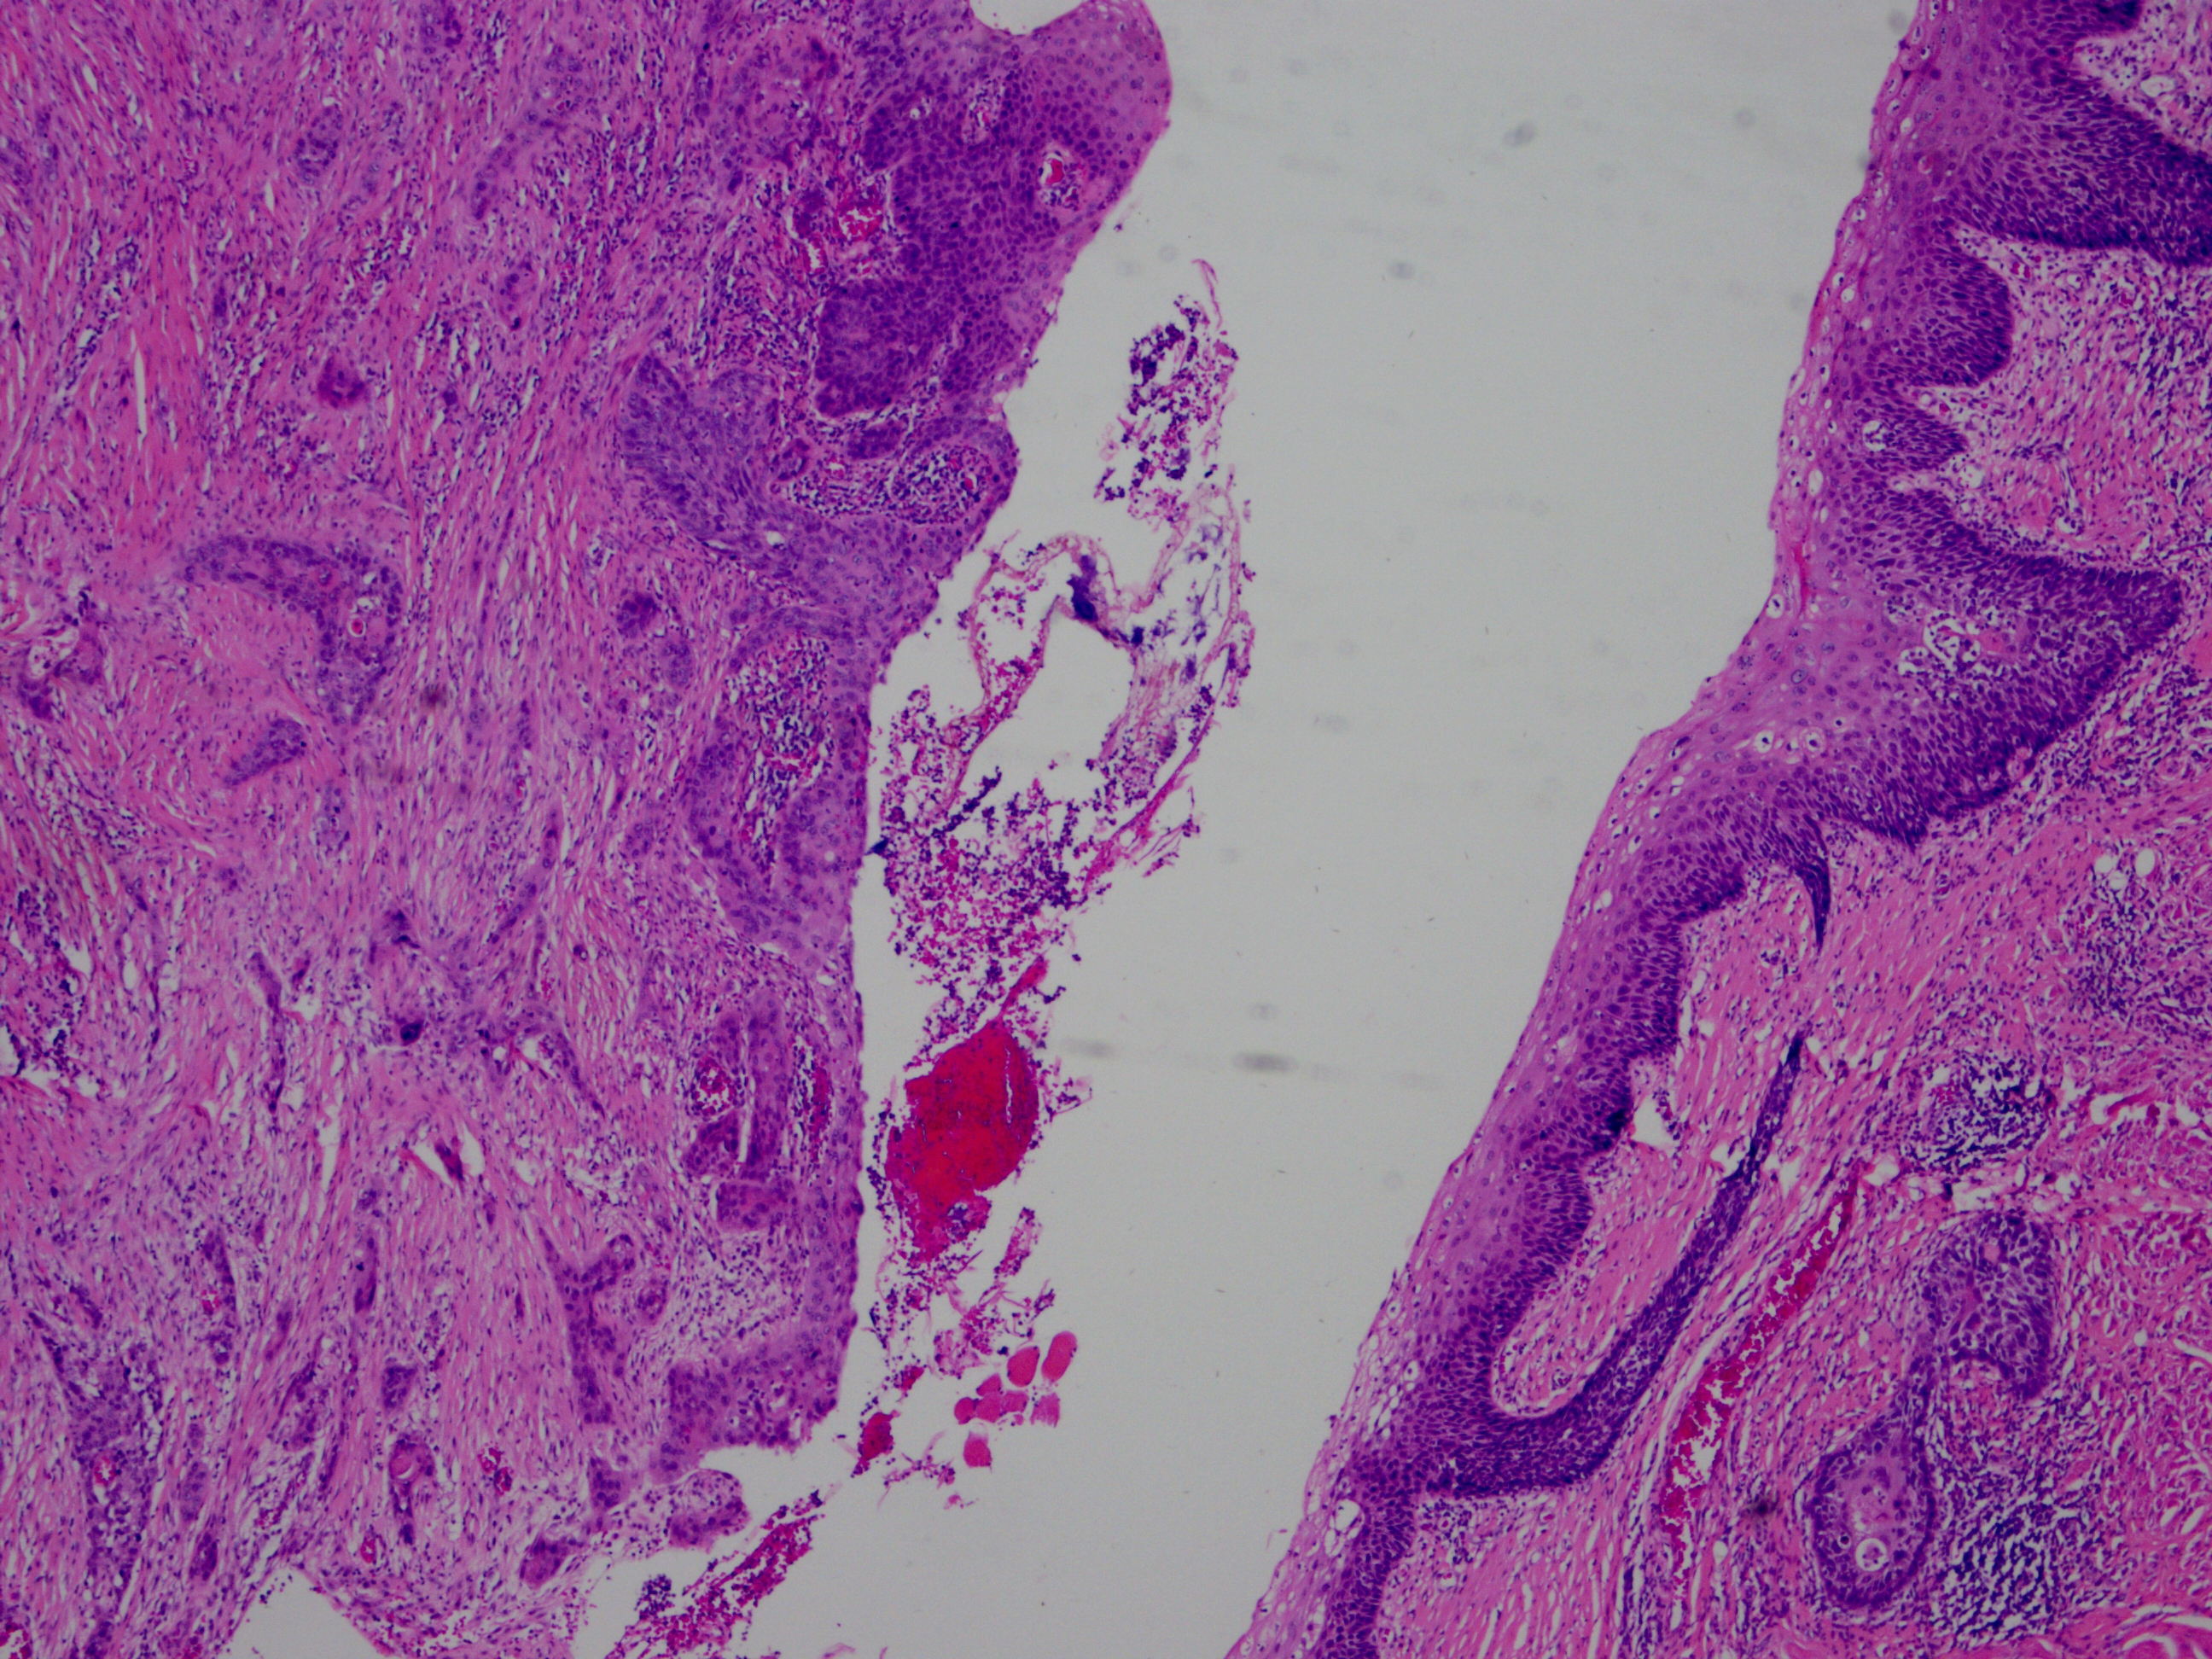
Above: 4x objective.
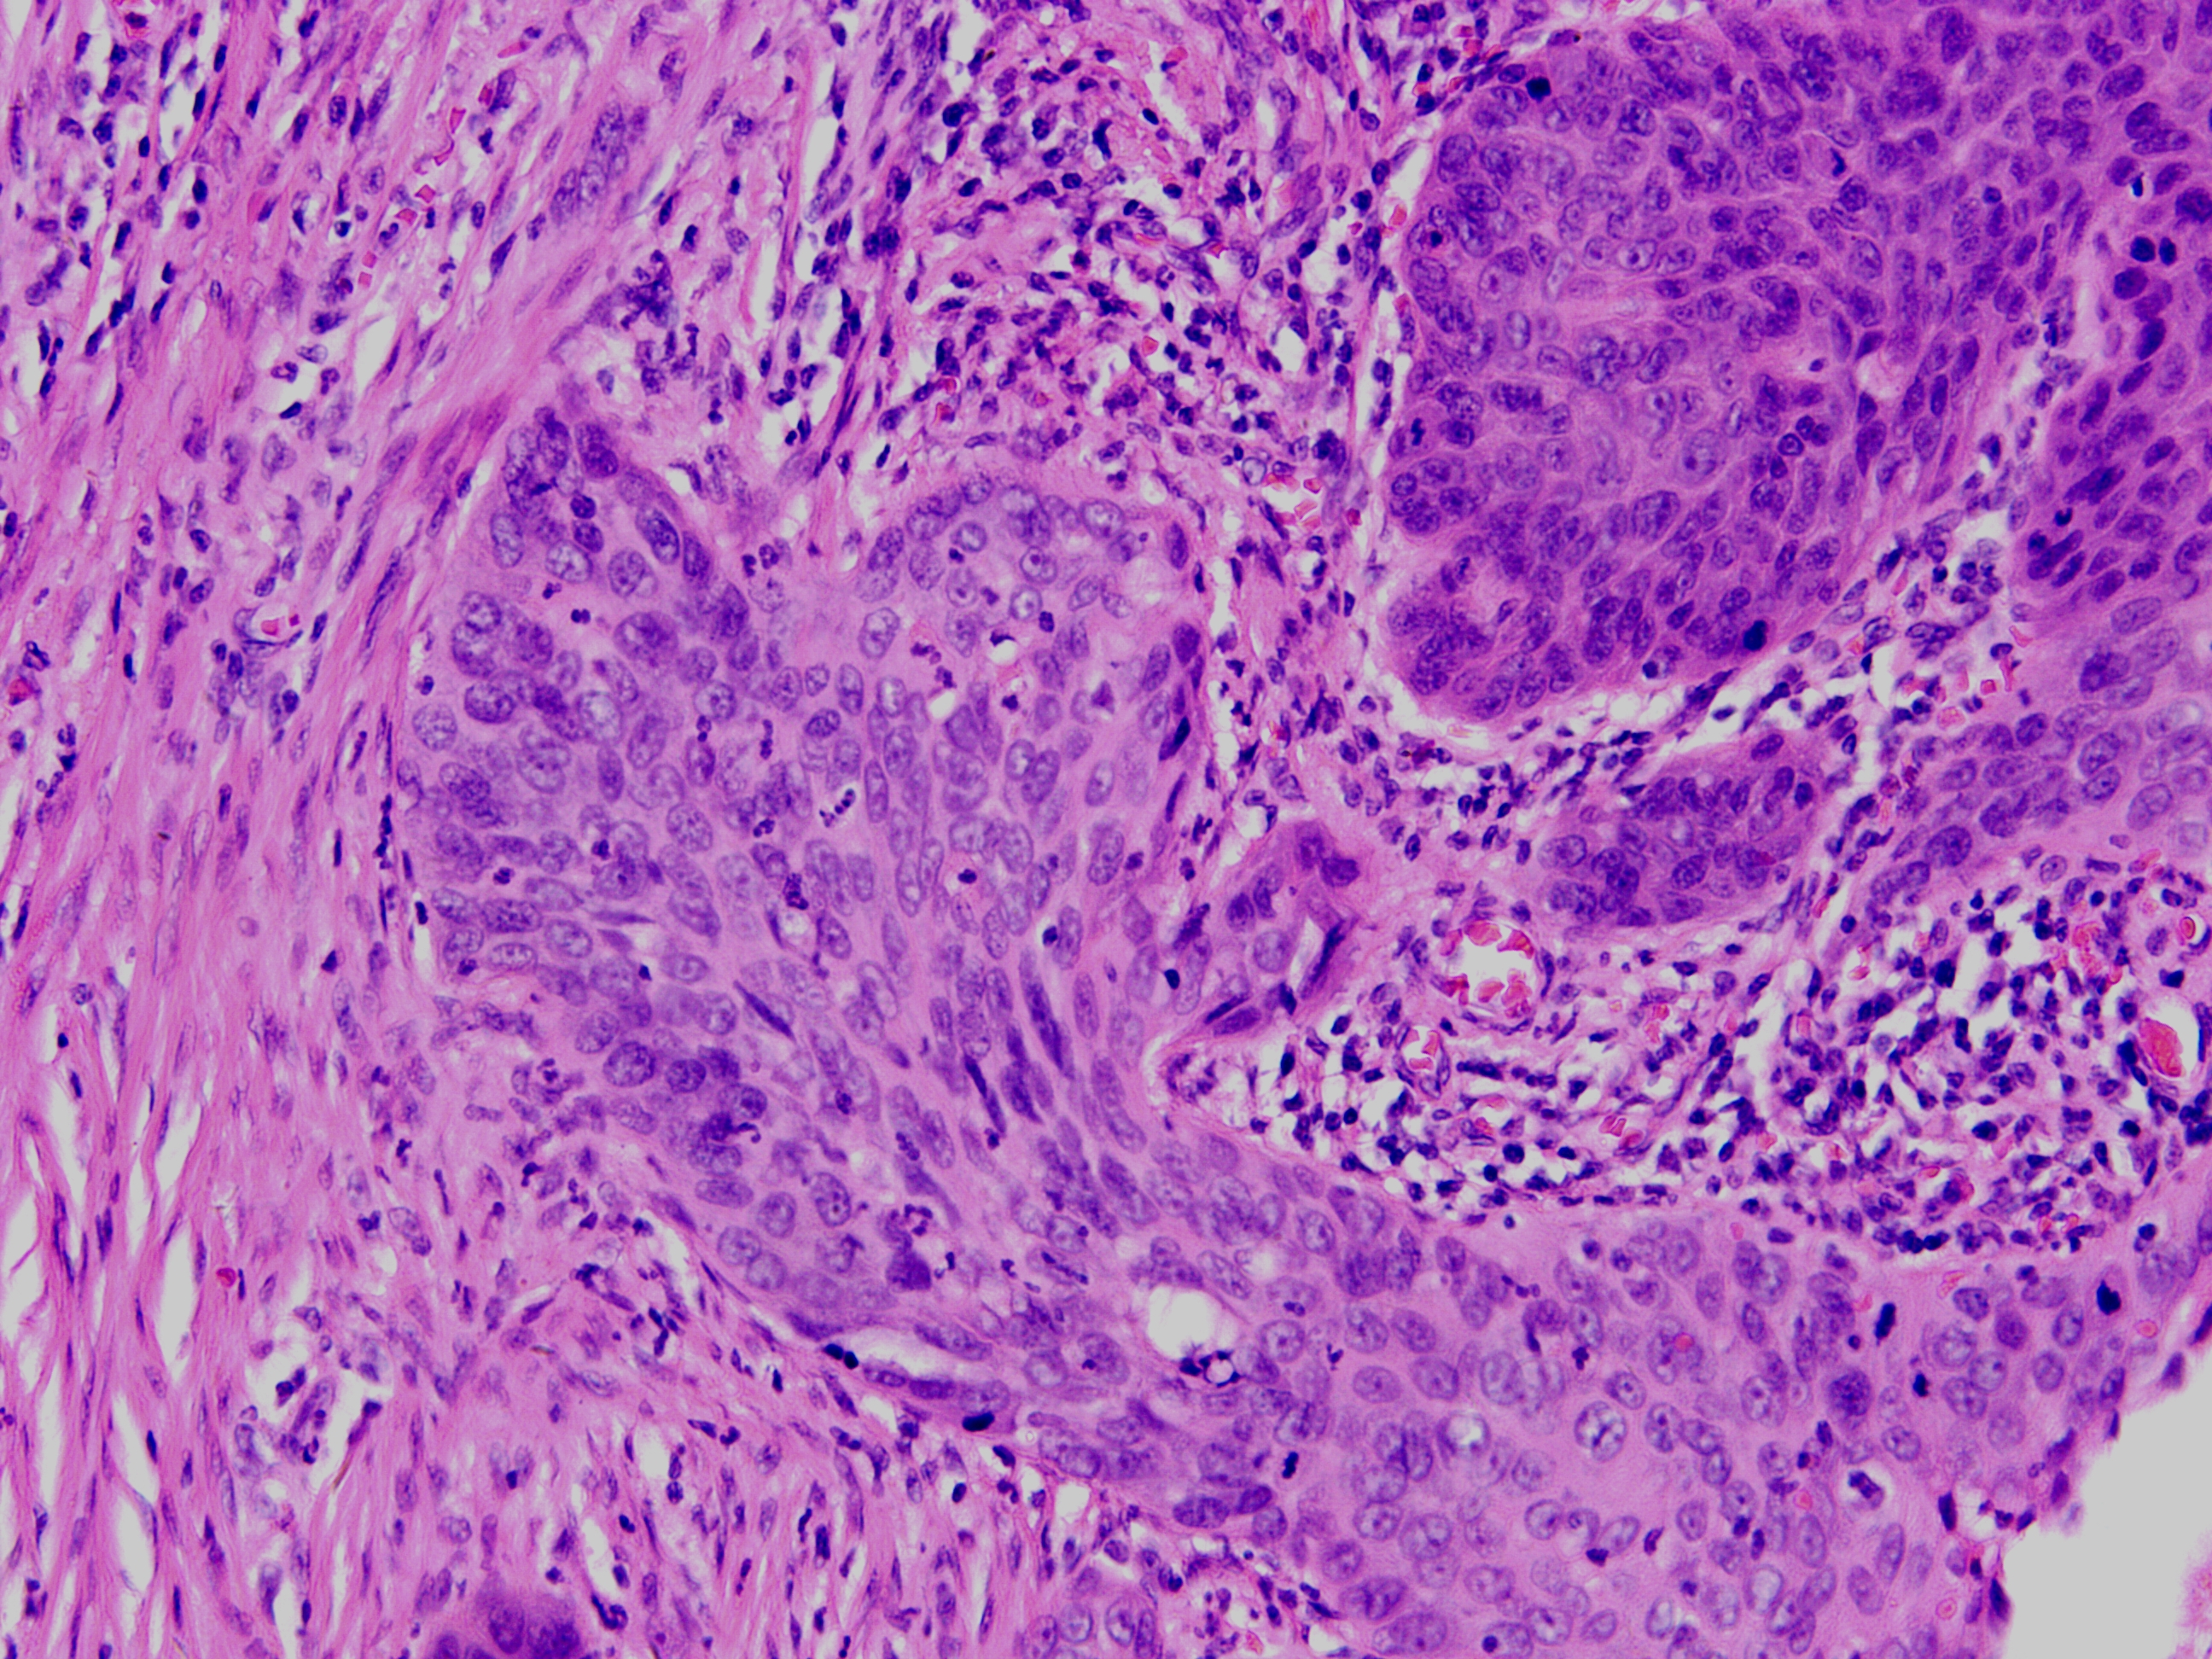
Above: 20x objective.
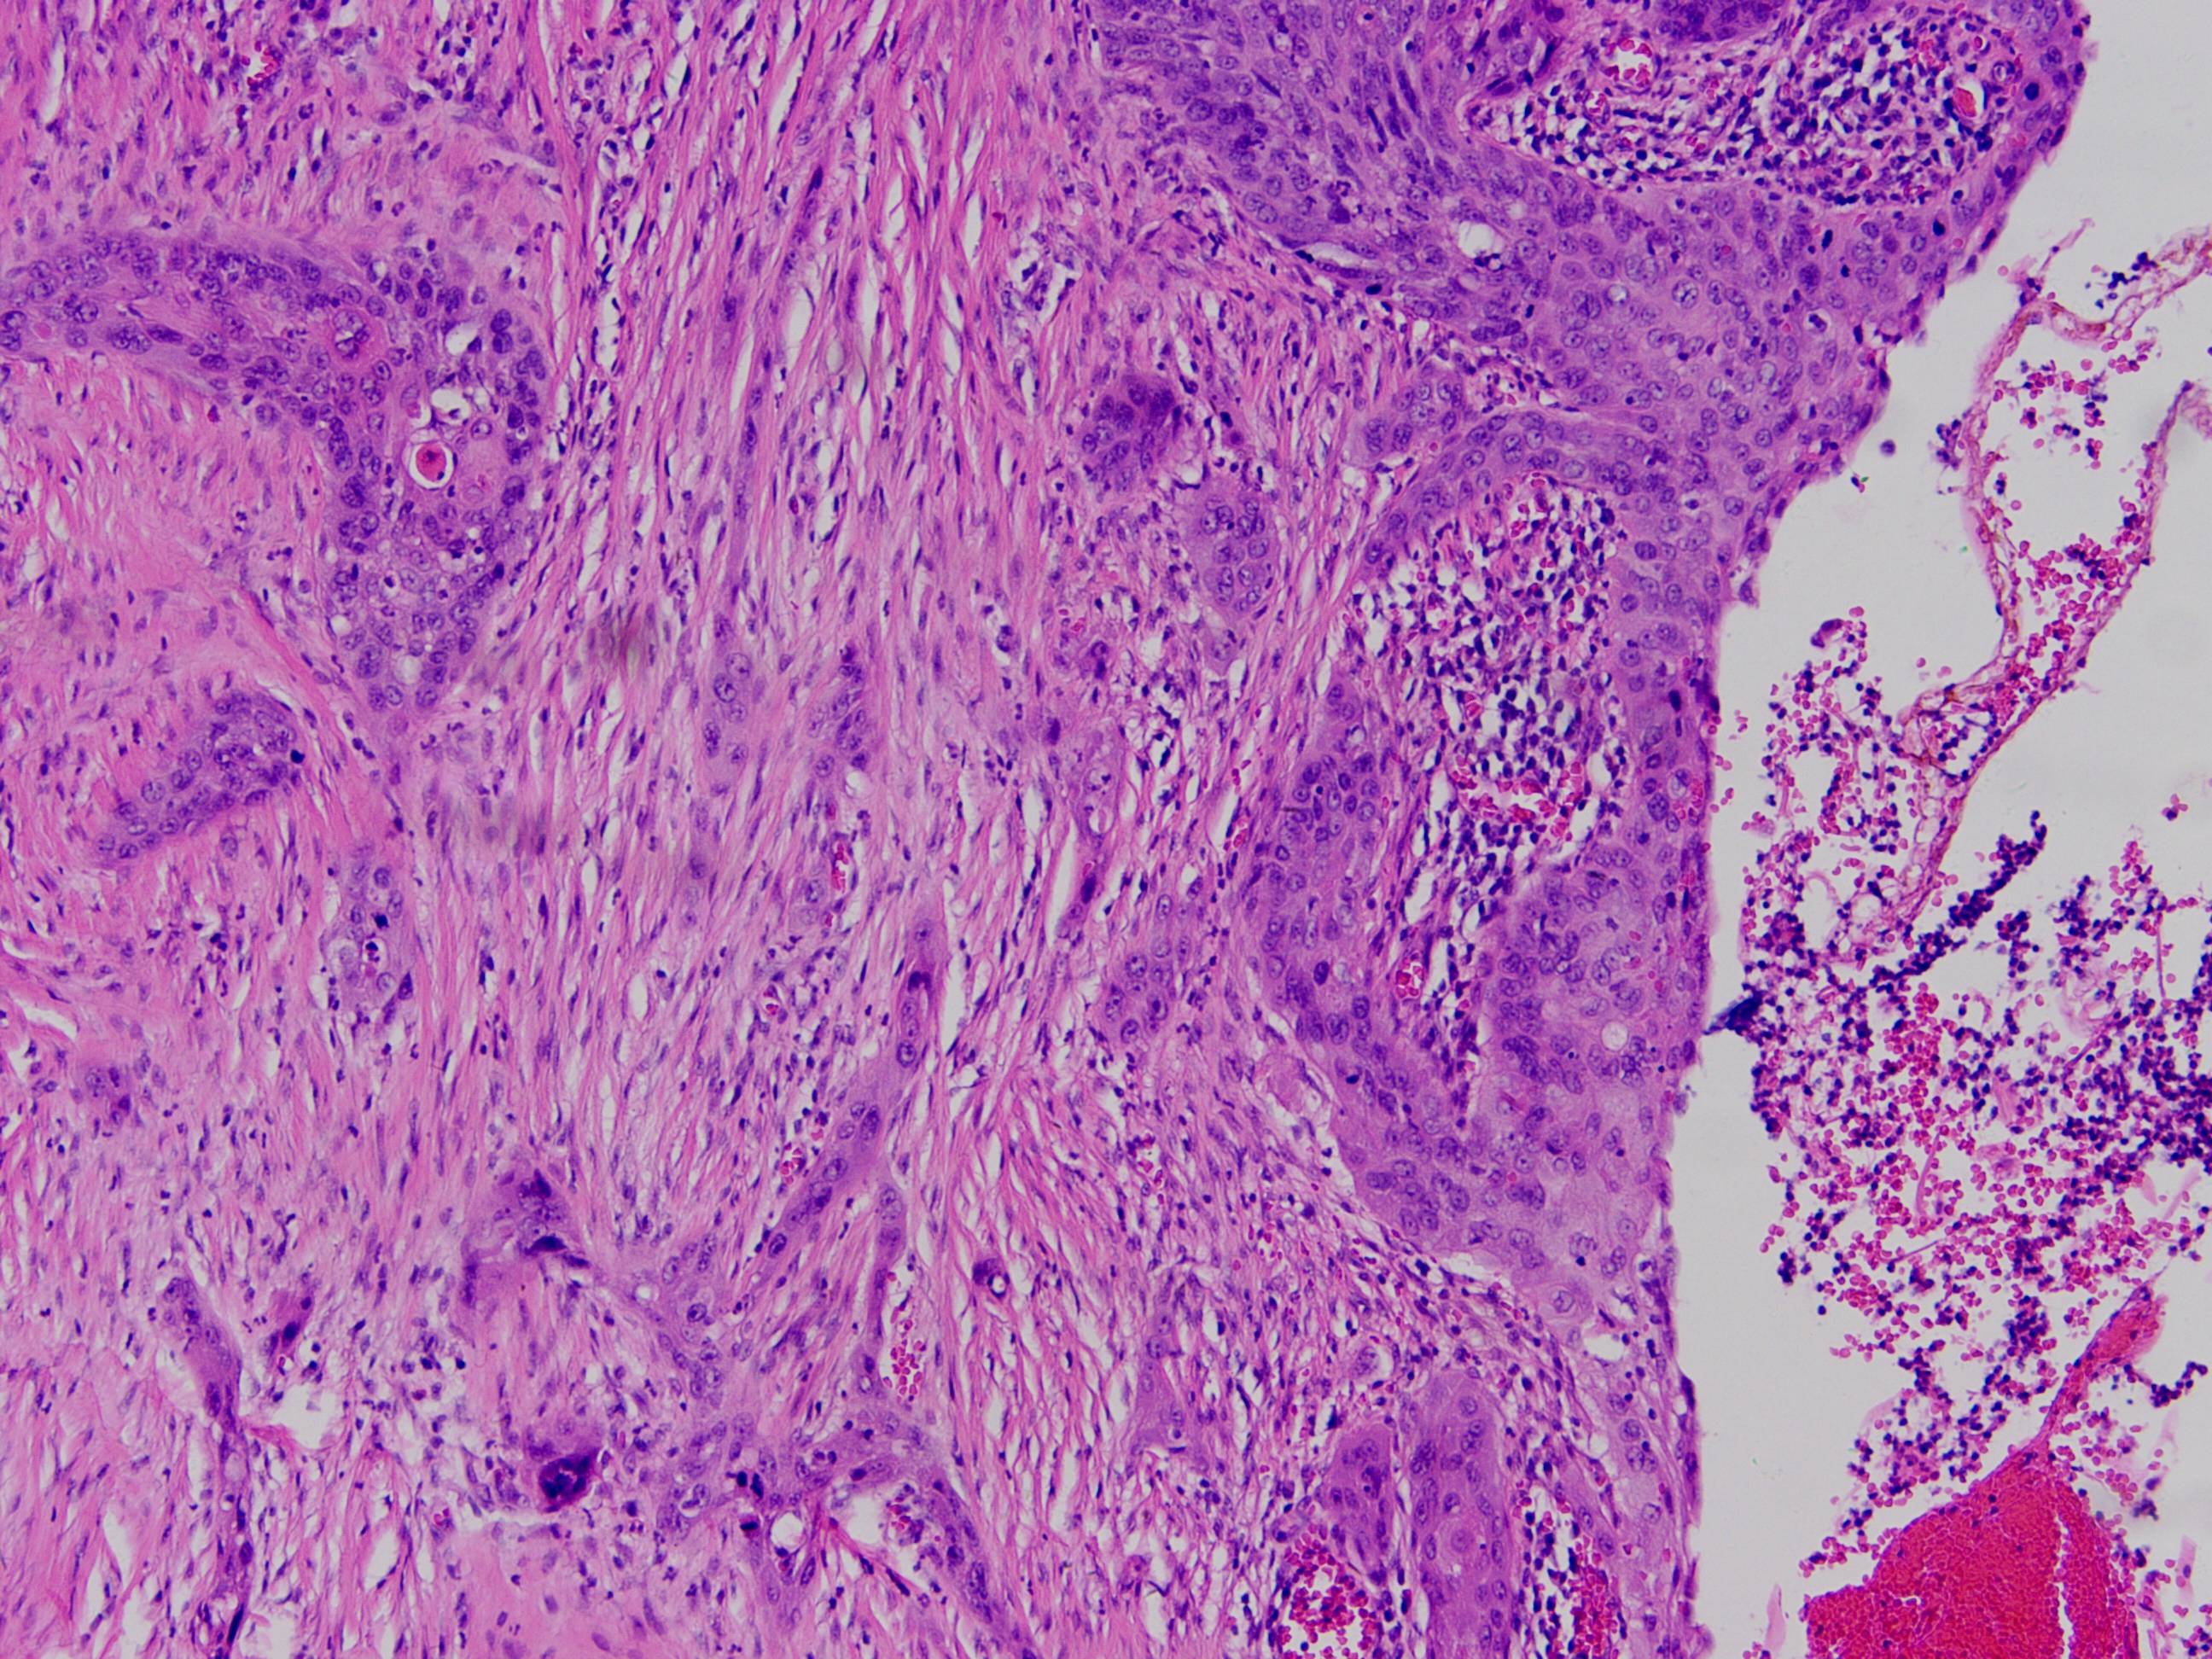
Above: 10x objective.
Light microscopy, hematoxylin and eosin stain, tissue from the floor of the mouth. In view is the lesion.
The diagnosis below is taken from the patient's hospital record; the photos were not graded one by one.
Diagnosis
Squamous cell carcinoma (SCC), moderately differentiated.